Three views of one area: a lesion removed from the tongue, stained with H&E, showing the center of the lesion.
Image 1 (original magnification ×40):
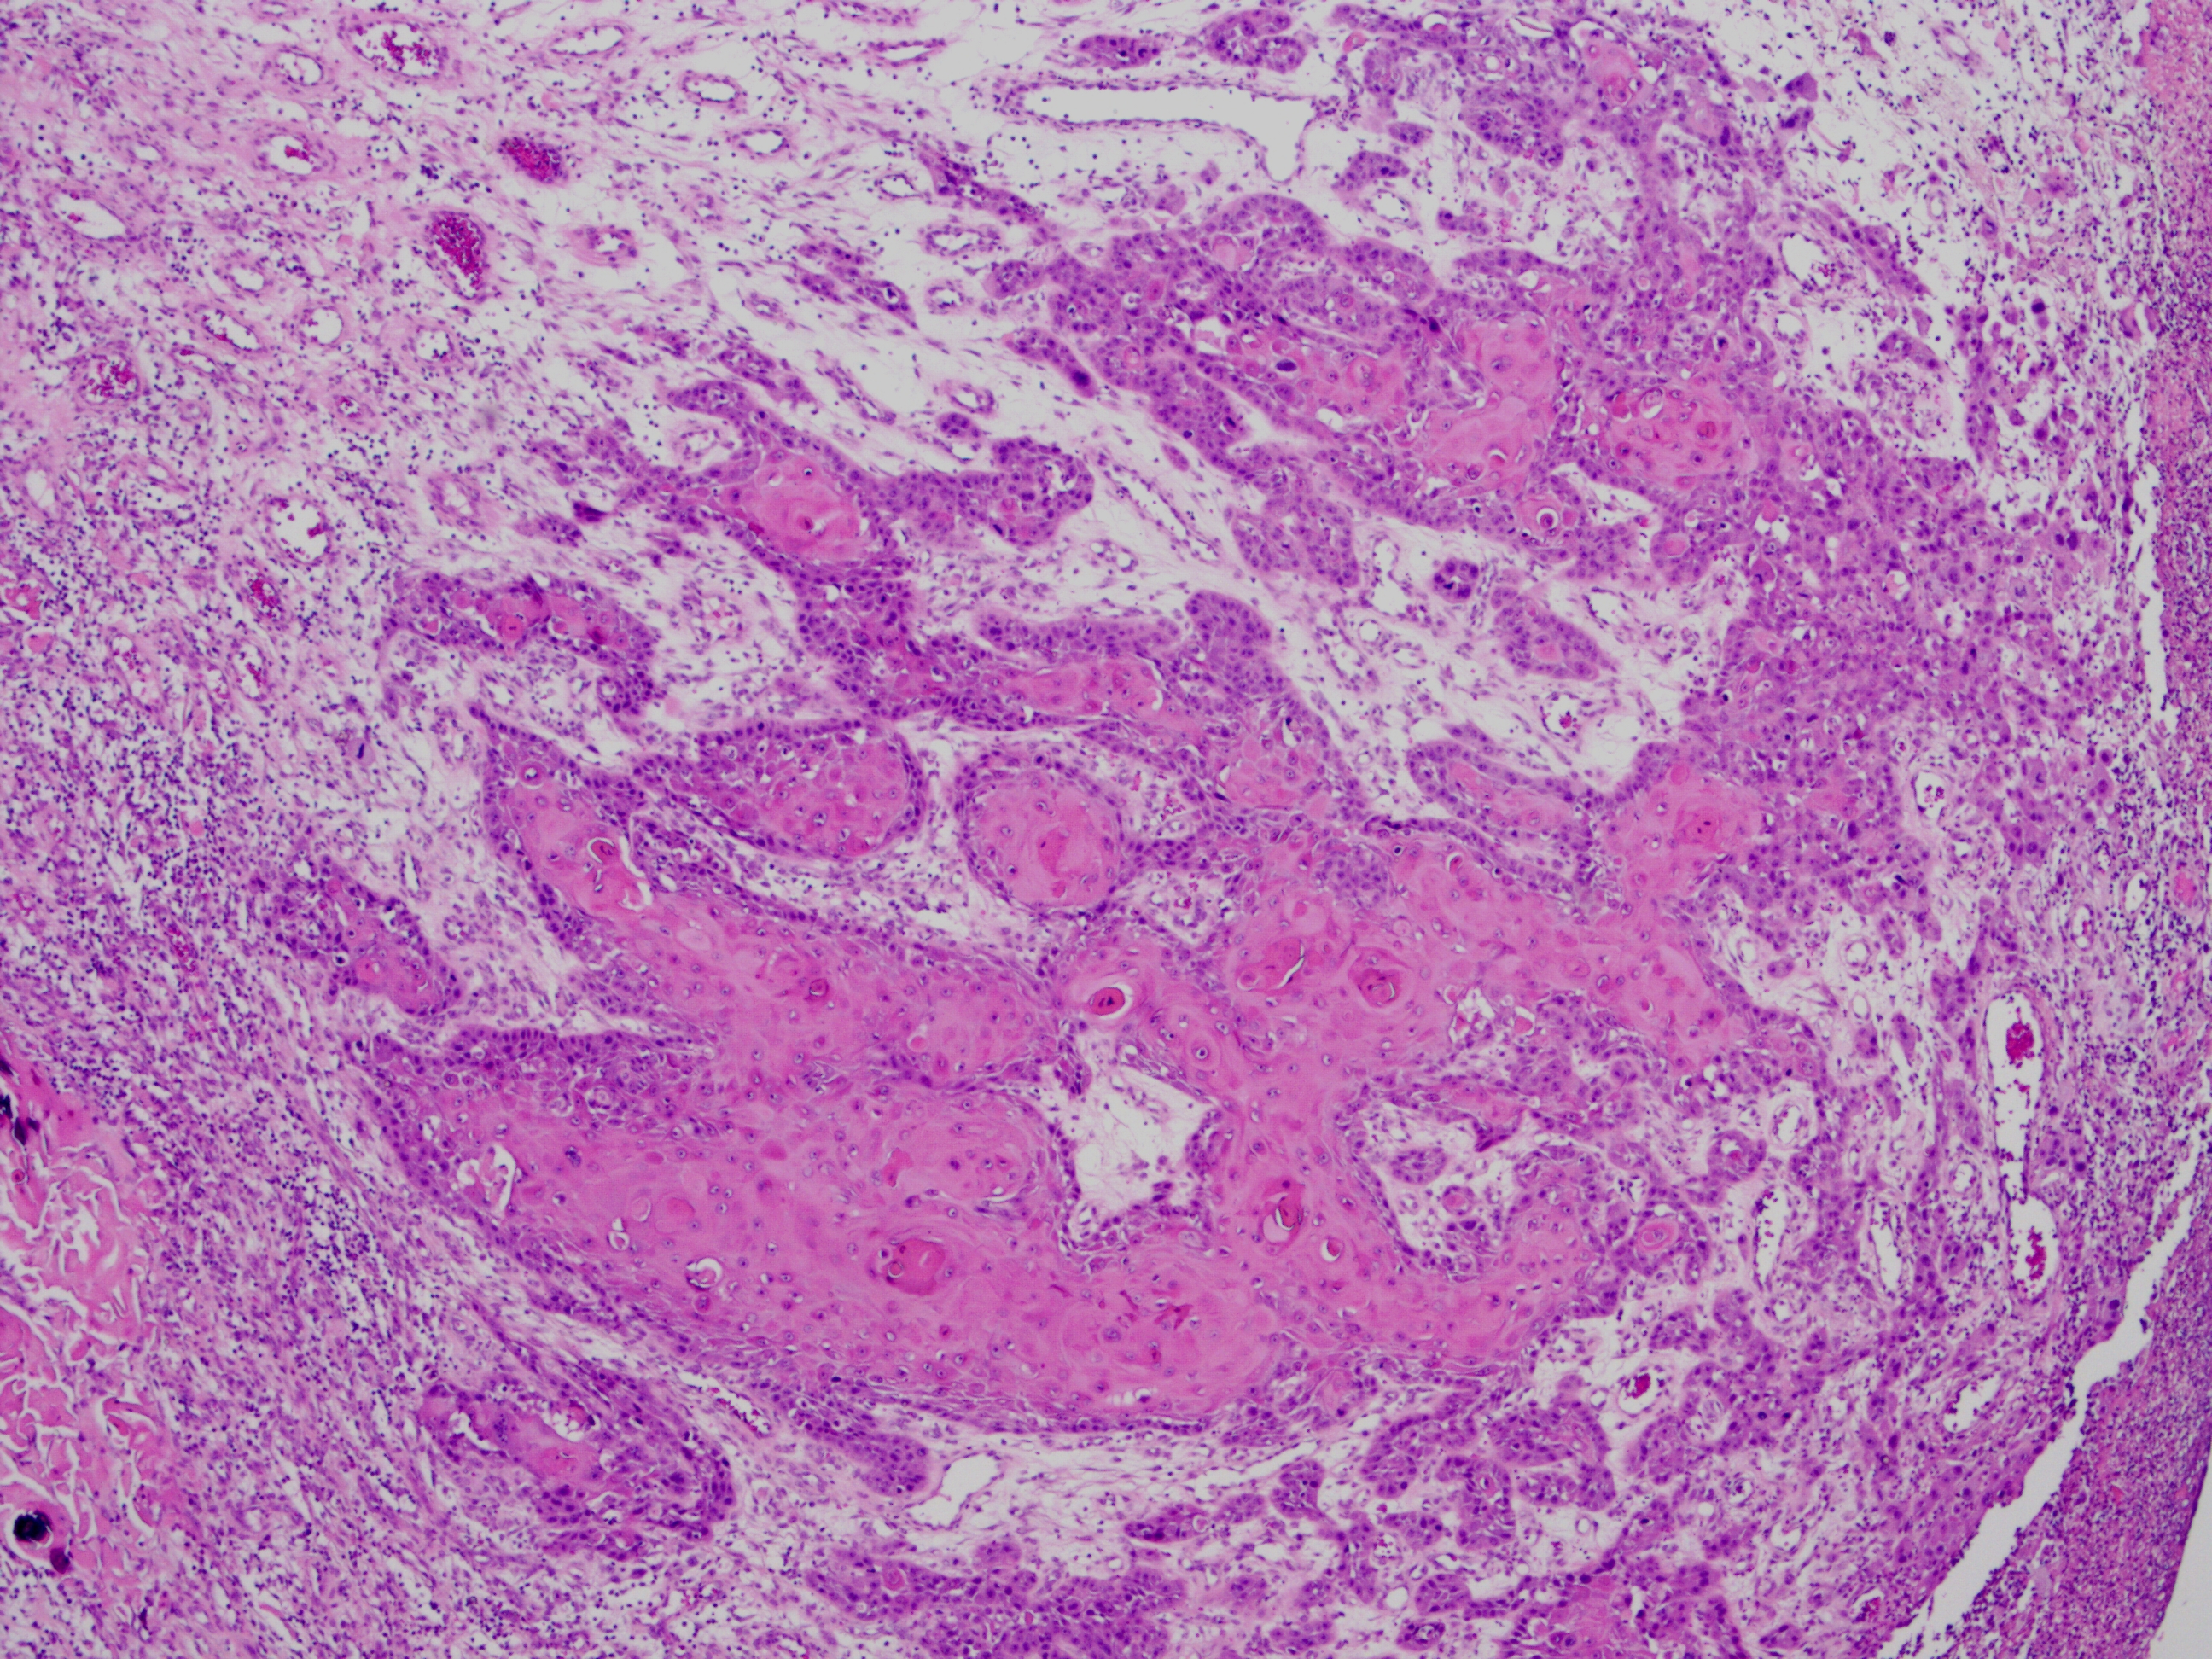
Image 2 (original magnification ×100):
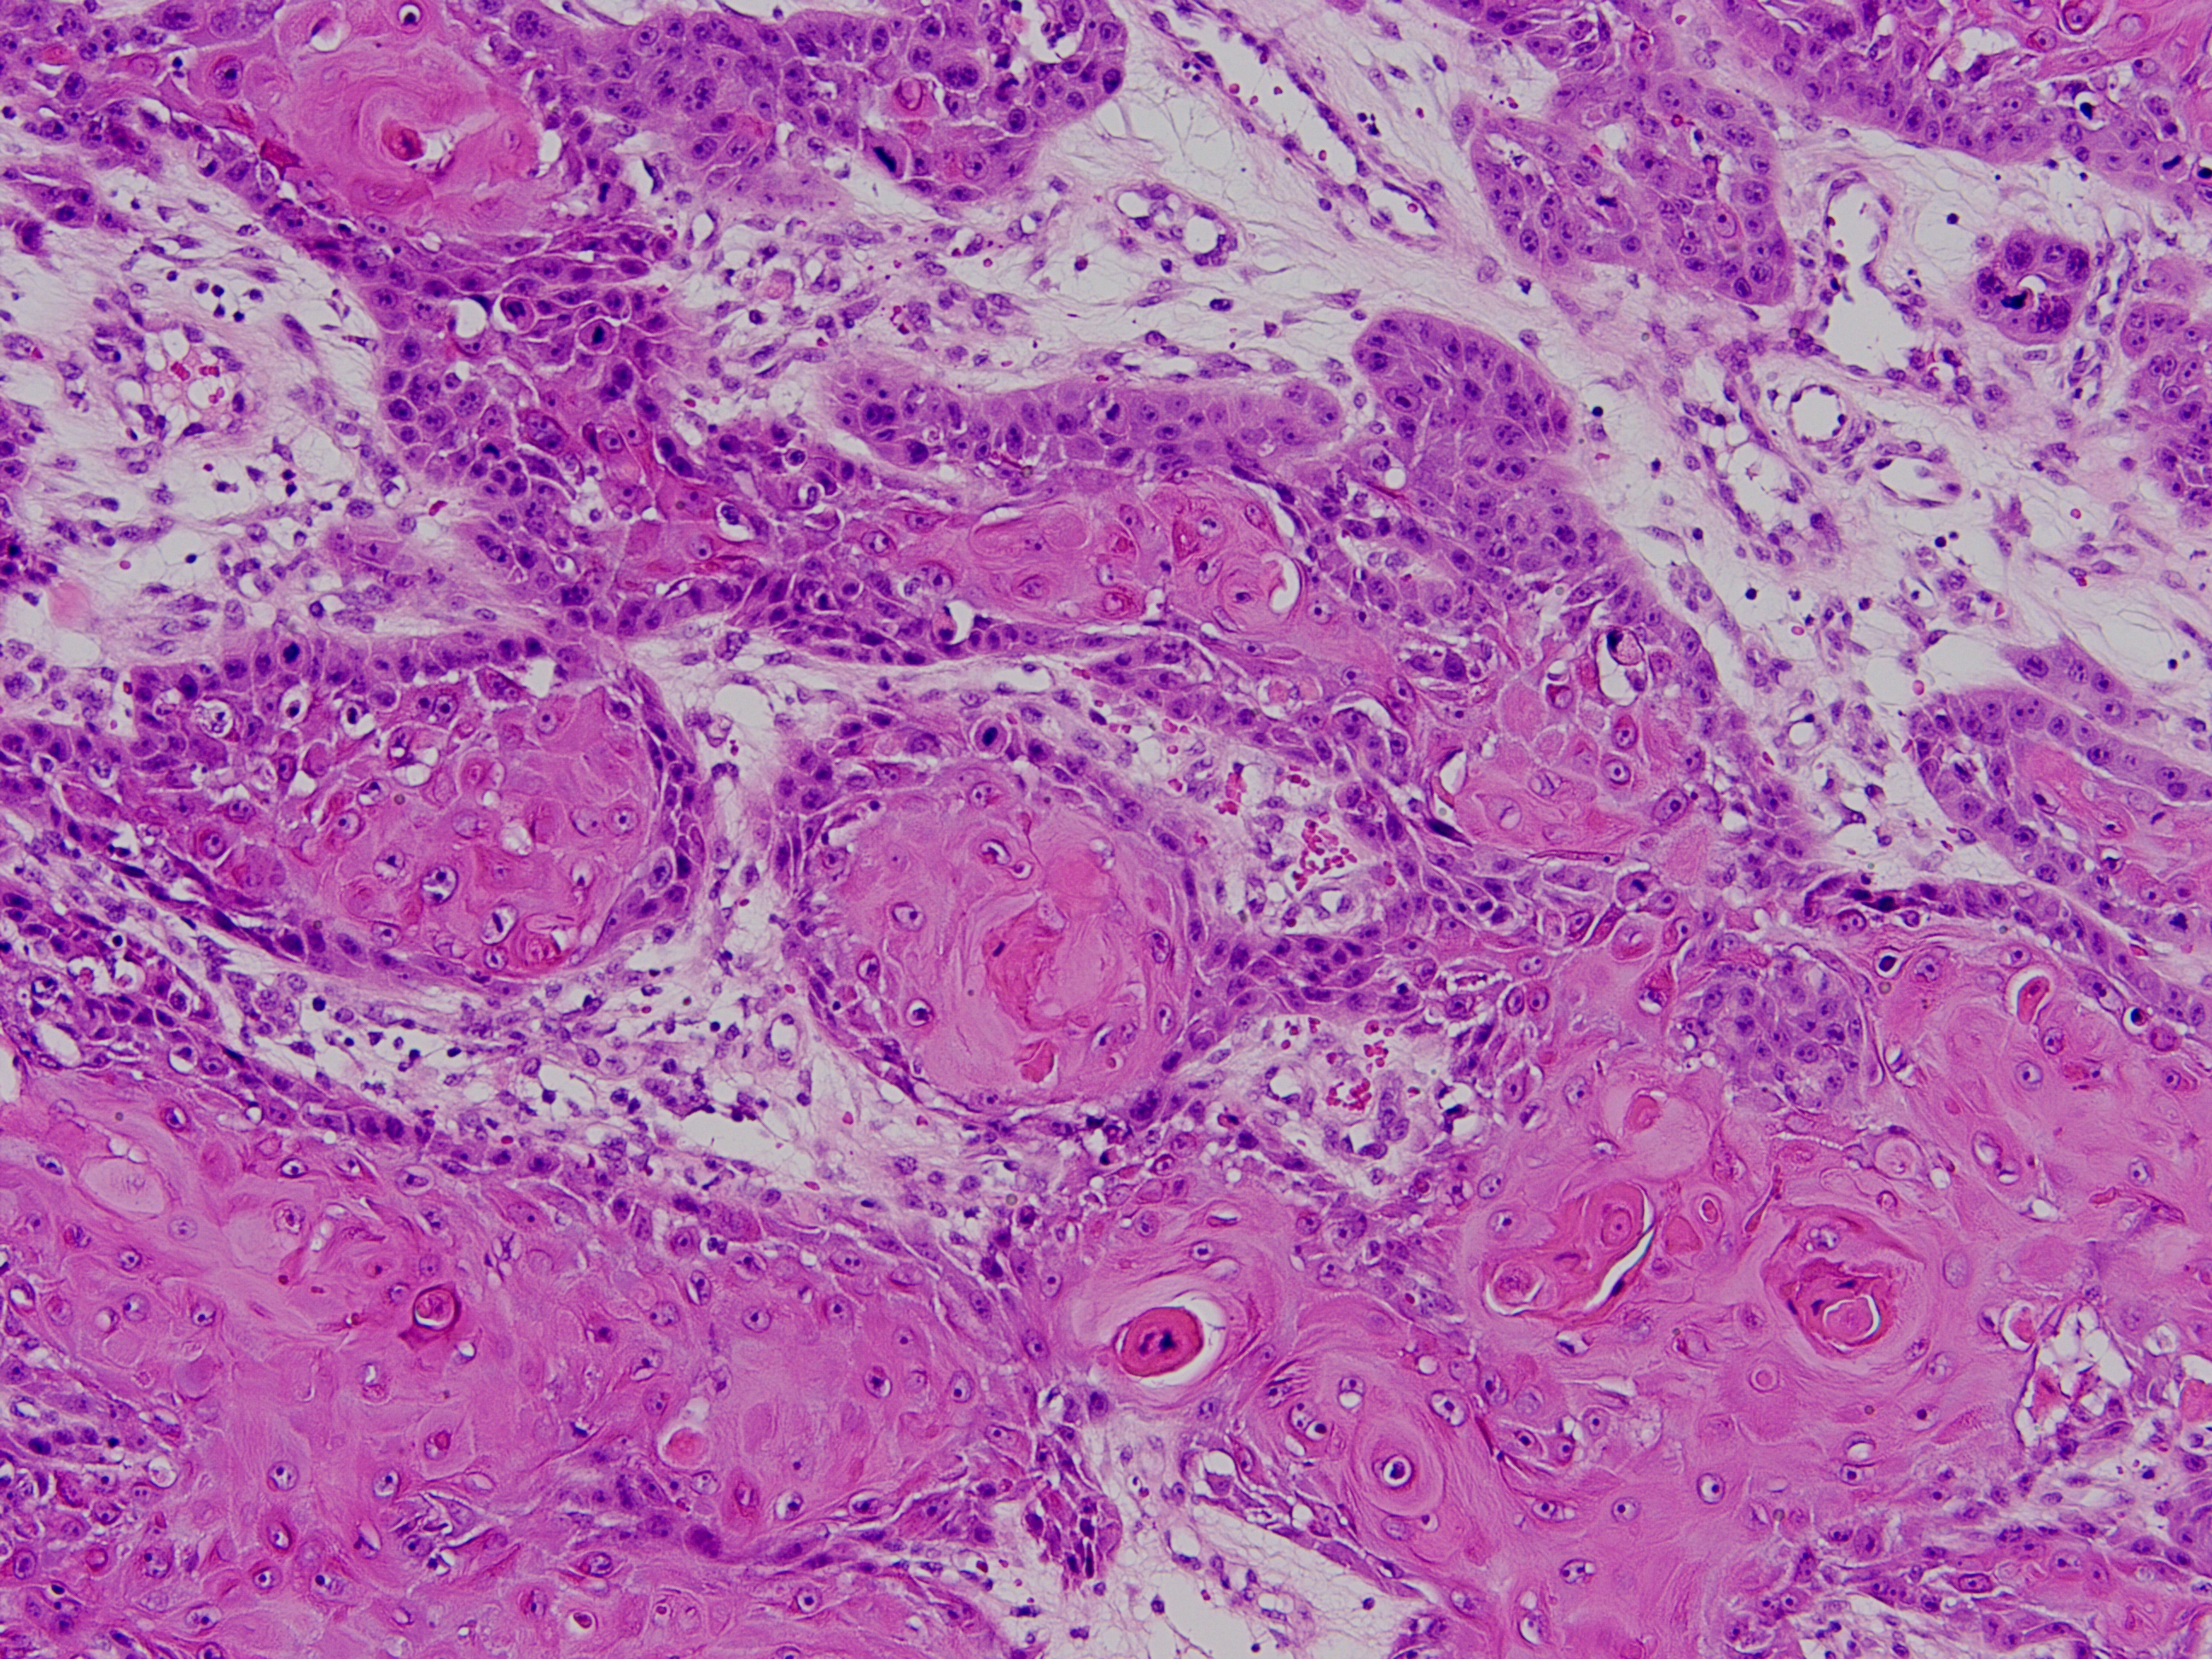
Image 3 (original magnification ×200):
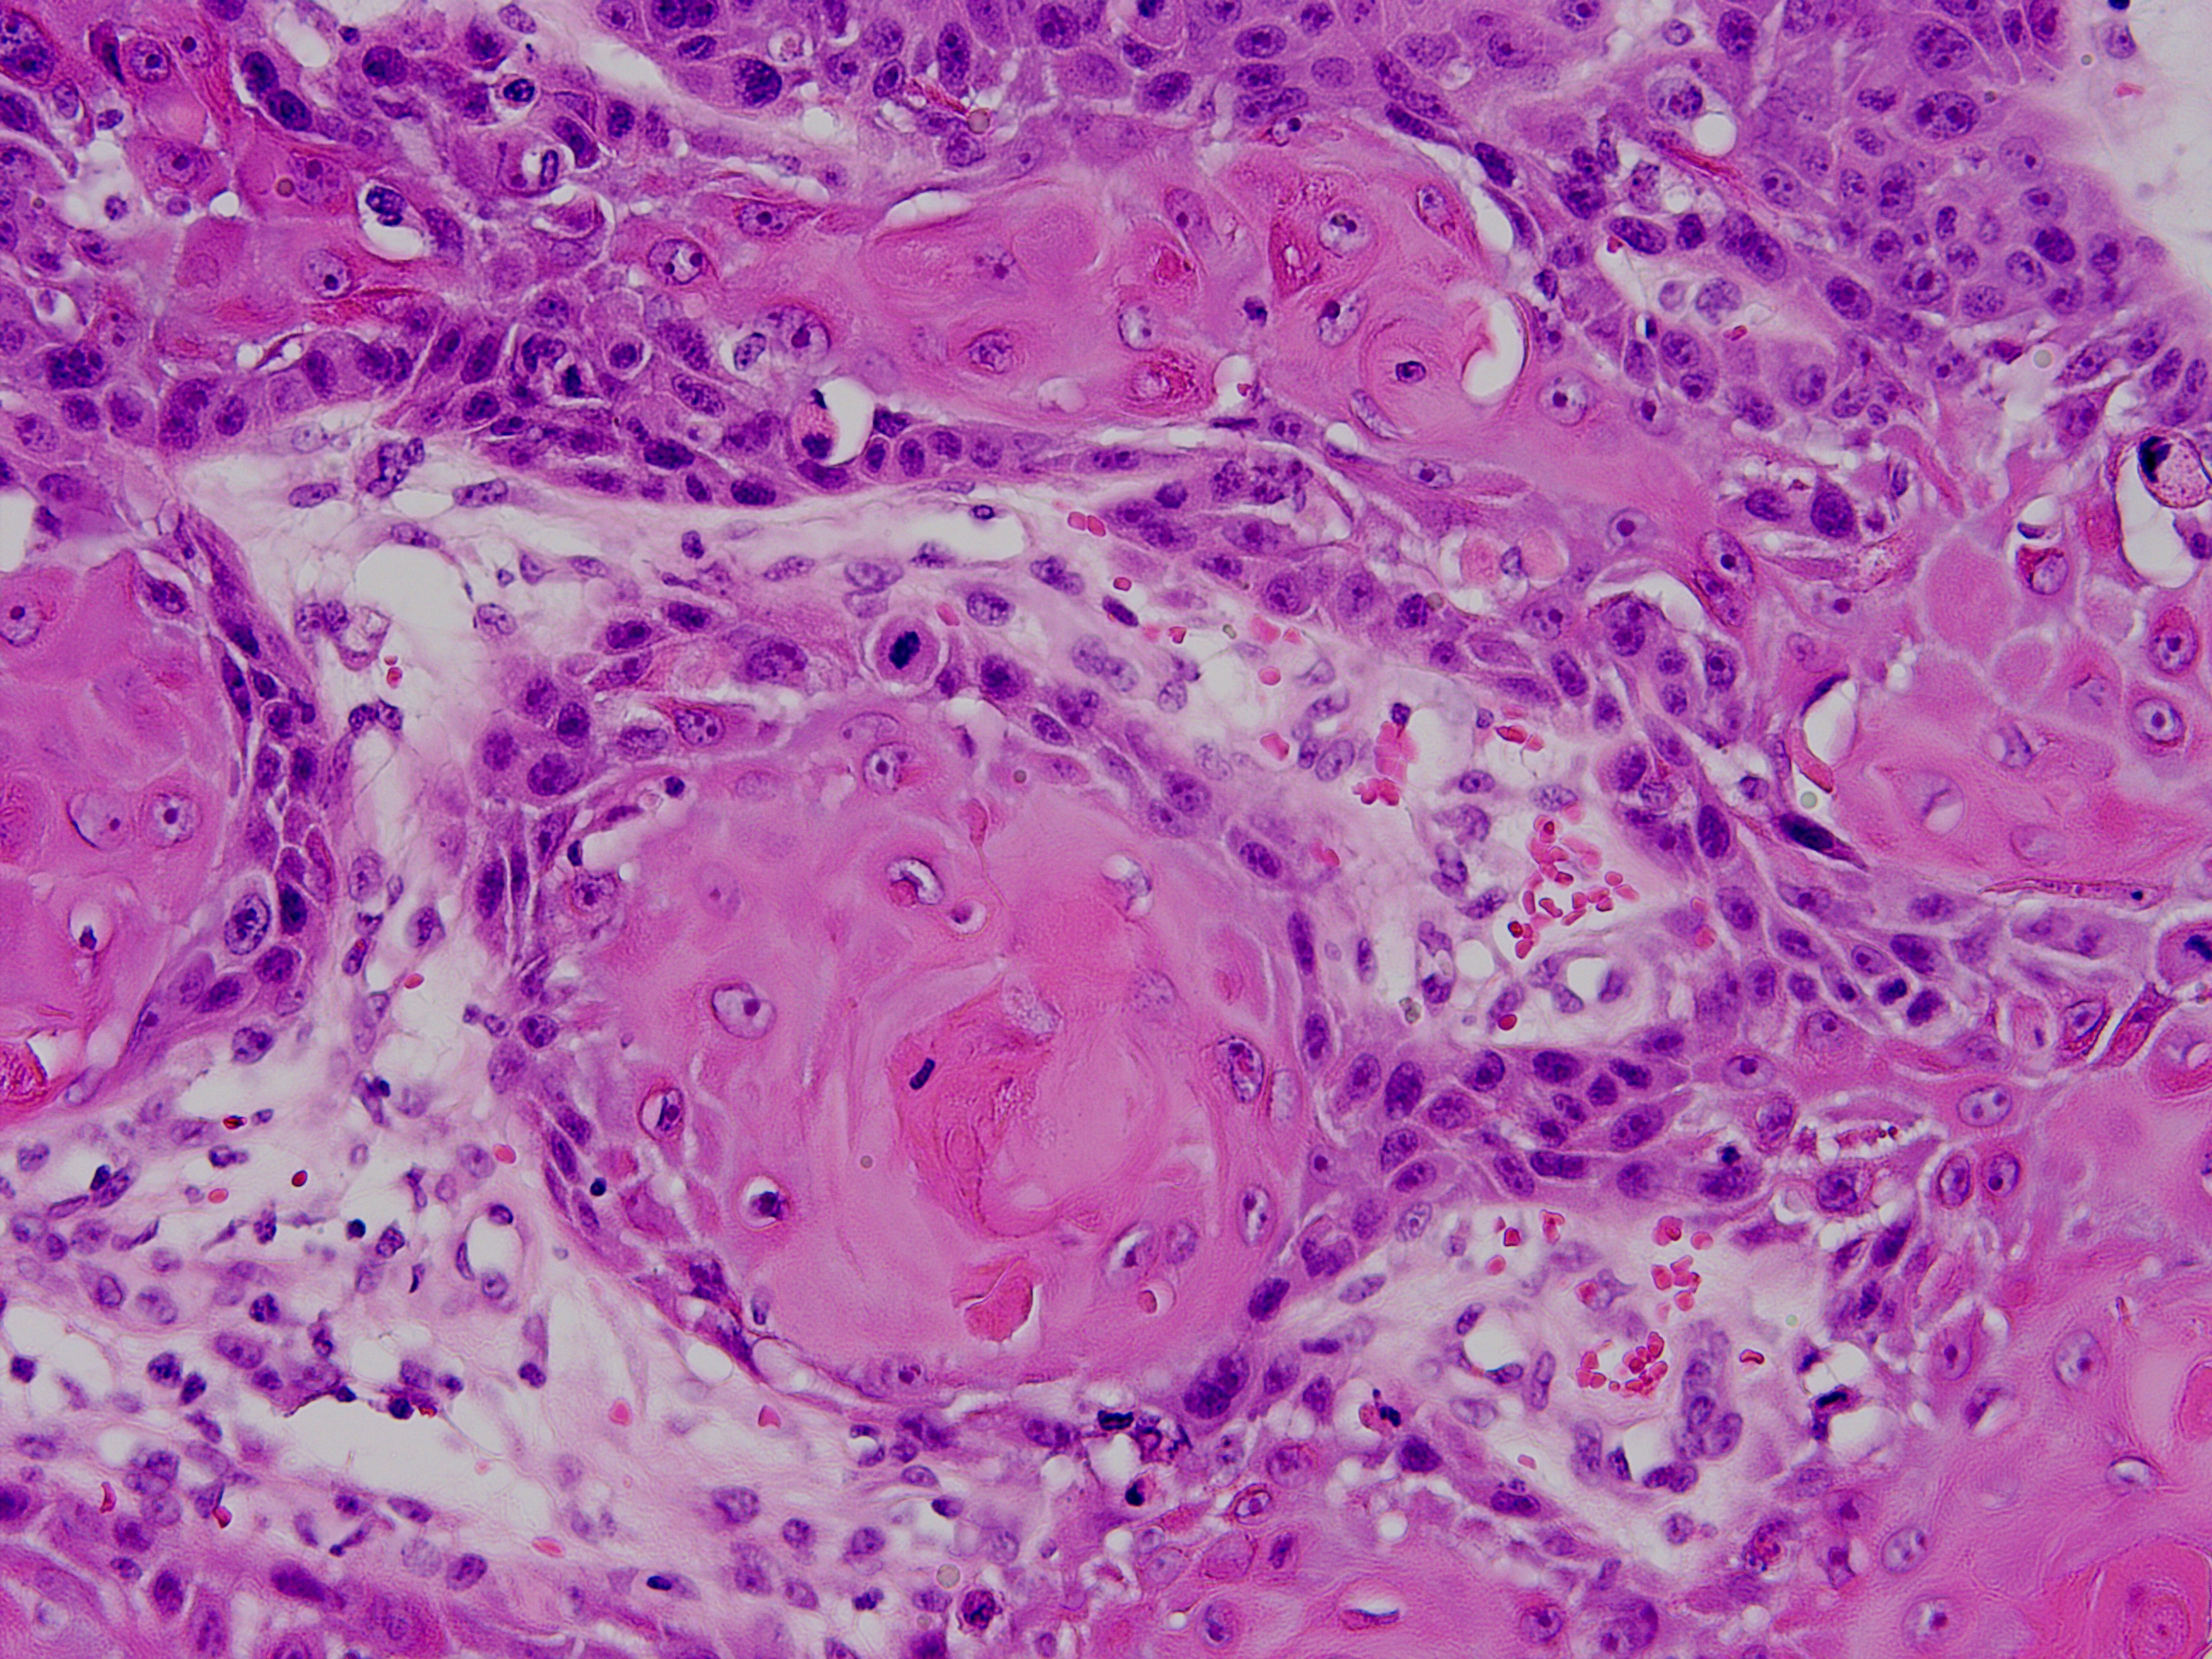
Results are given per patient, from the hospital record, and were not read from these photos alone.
The tumor was diagnosed as well differentiated squamous cell carcinoma of the tongue. The record also documents lymph node metastasis. There is no record of perineural invasion or vascular invasion. The record gives the surgical margin as clear of tumor.